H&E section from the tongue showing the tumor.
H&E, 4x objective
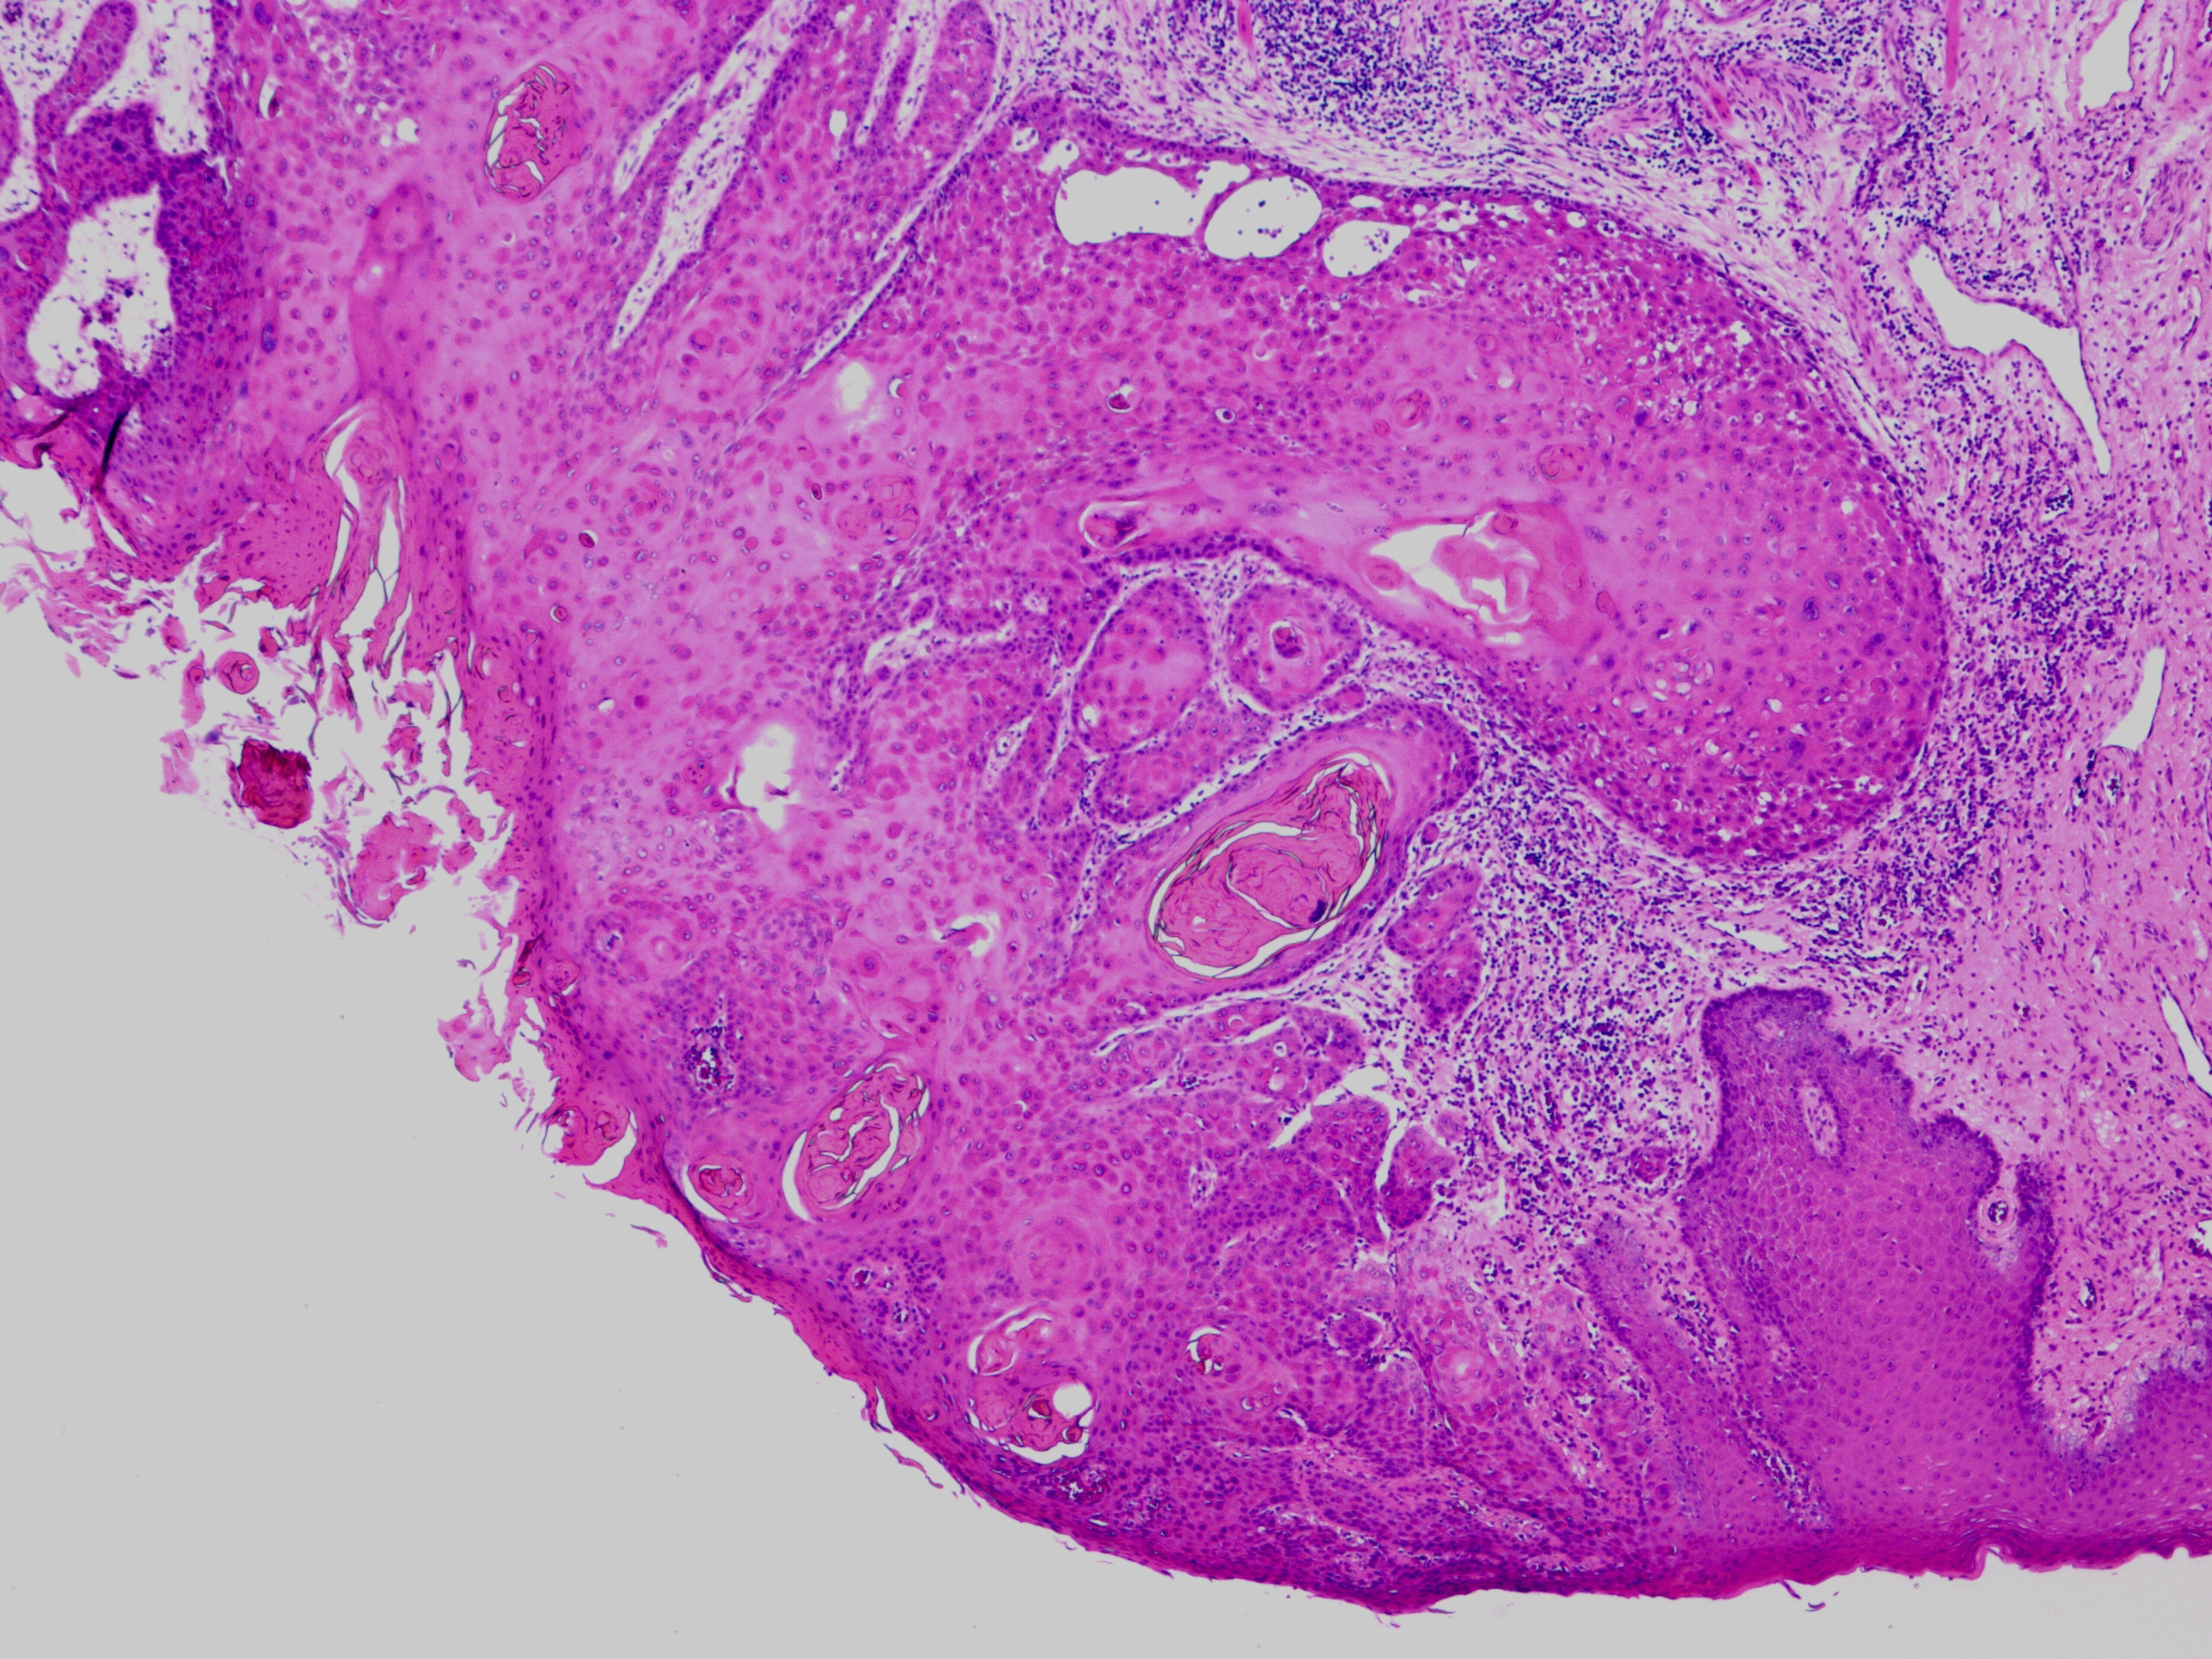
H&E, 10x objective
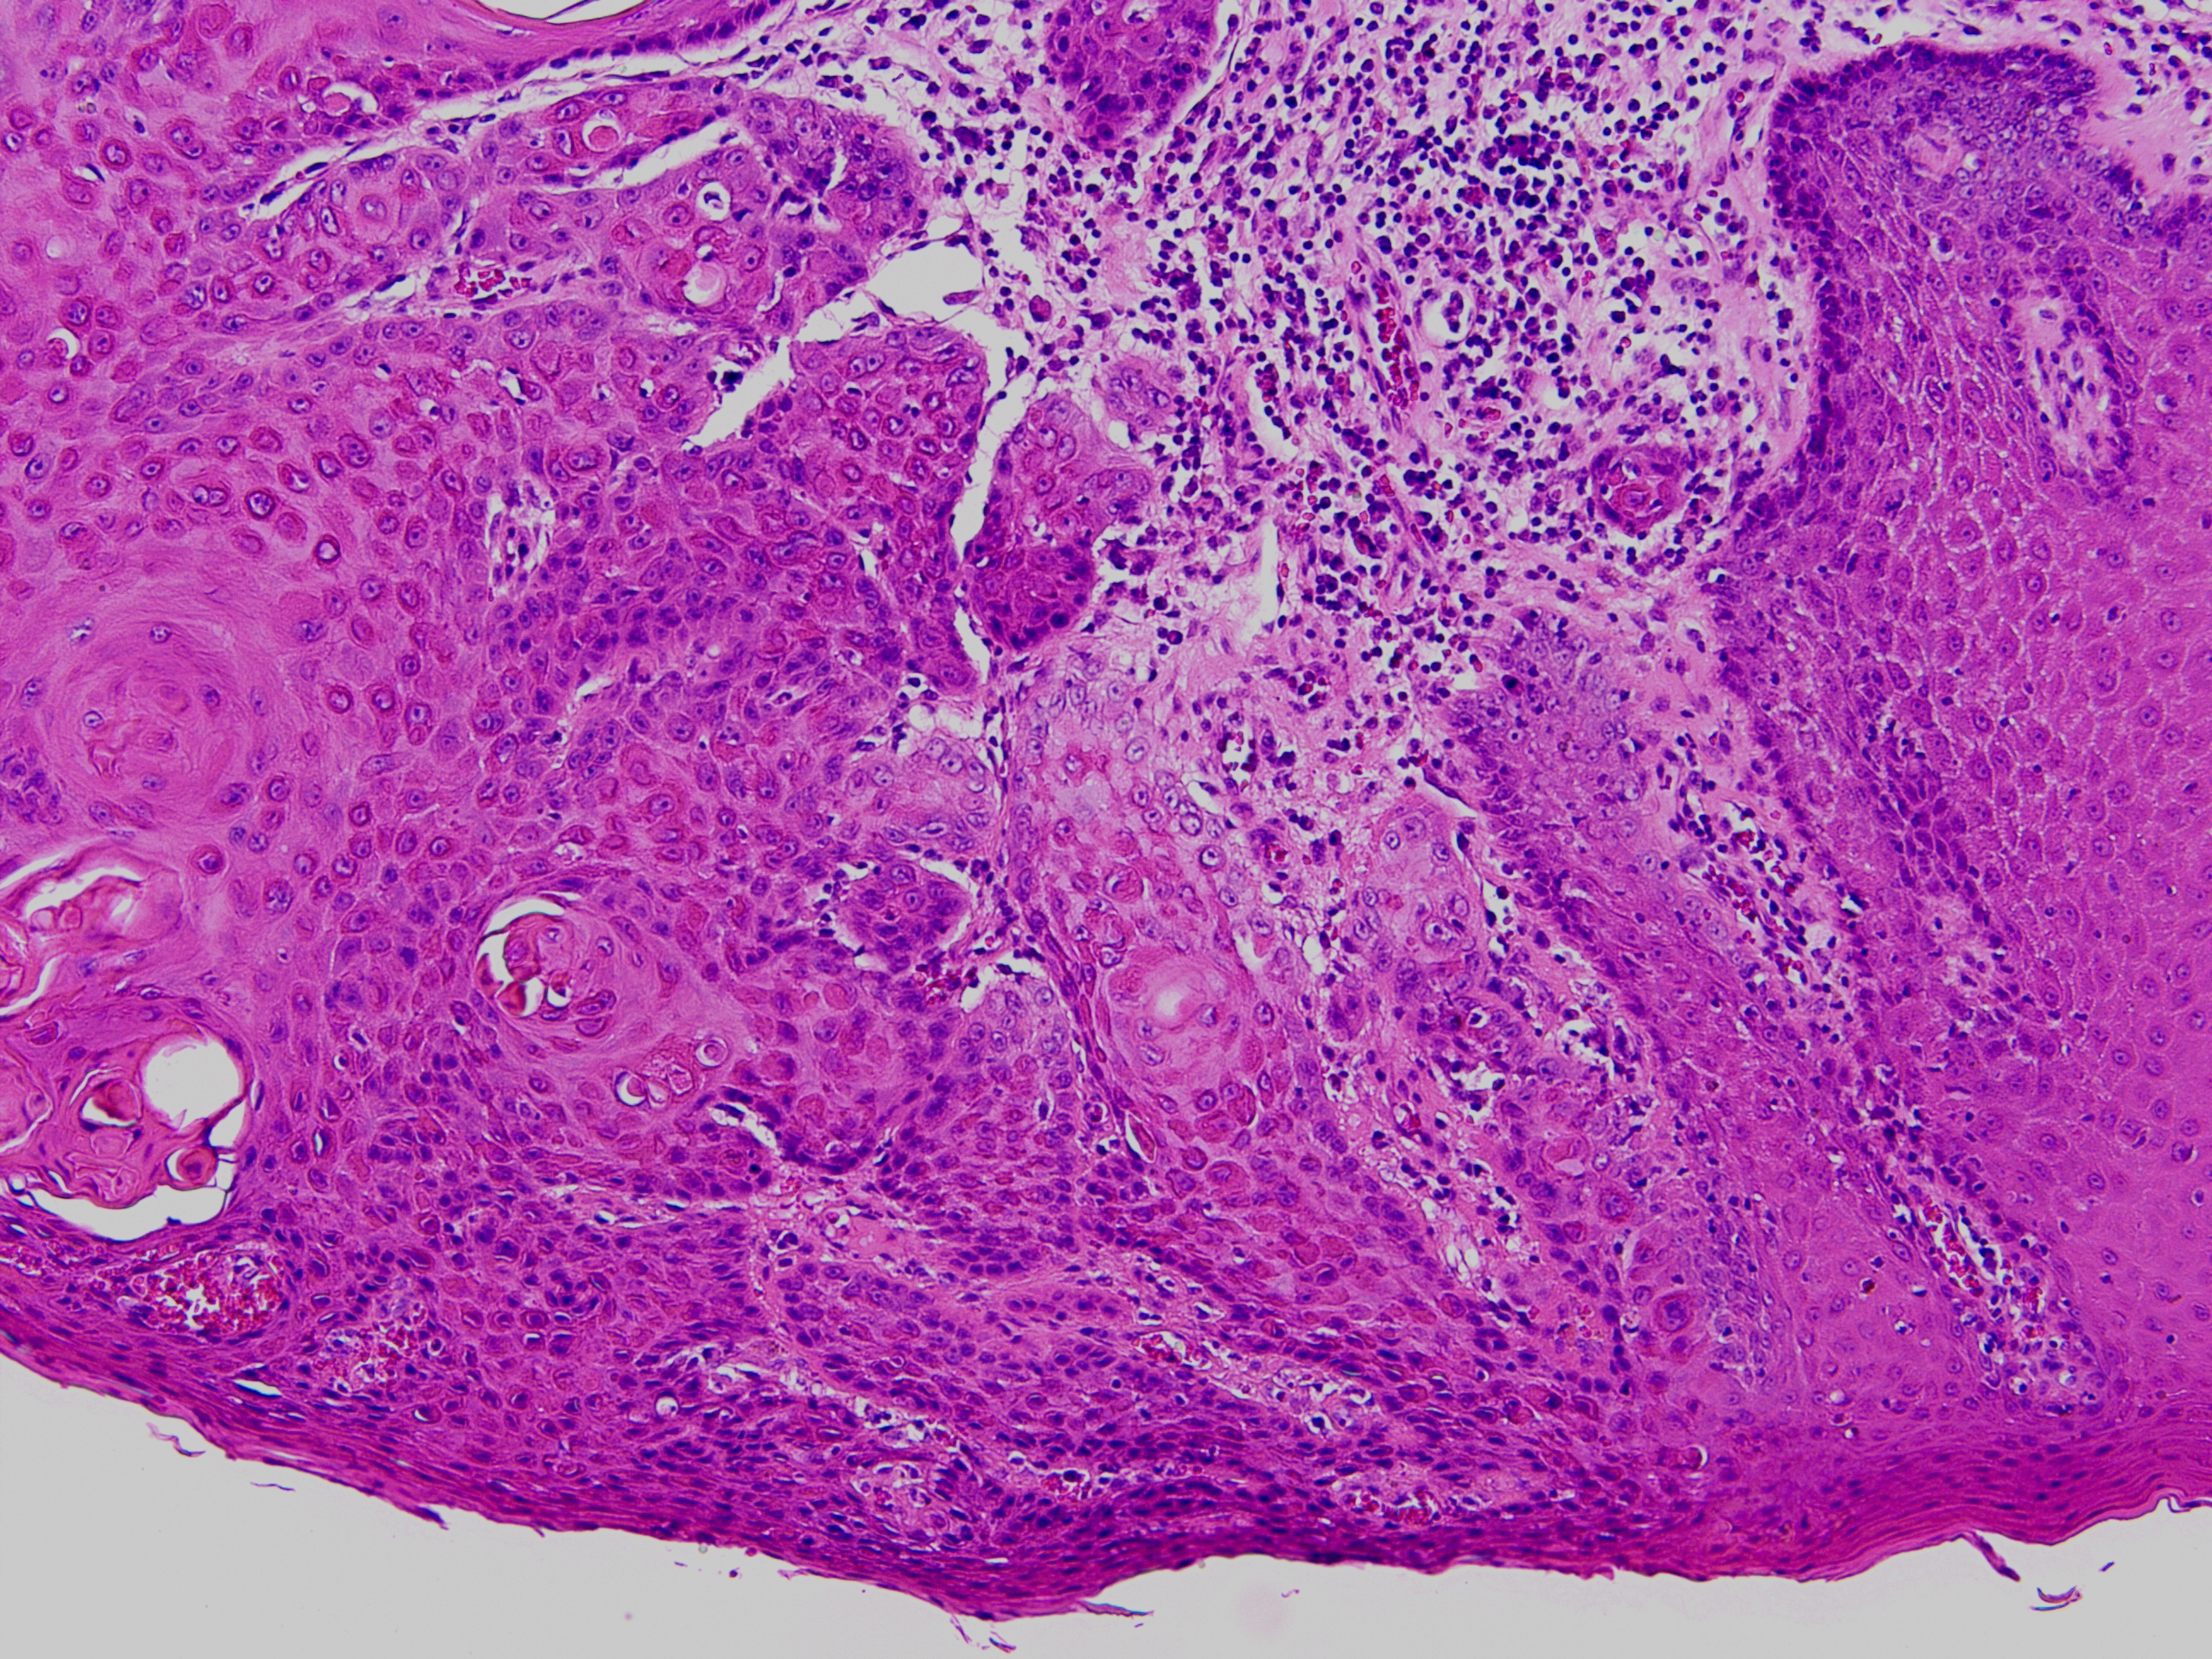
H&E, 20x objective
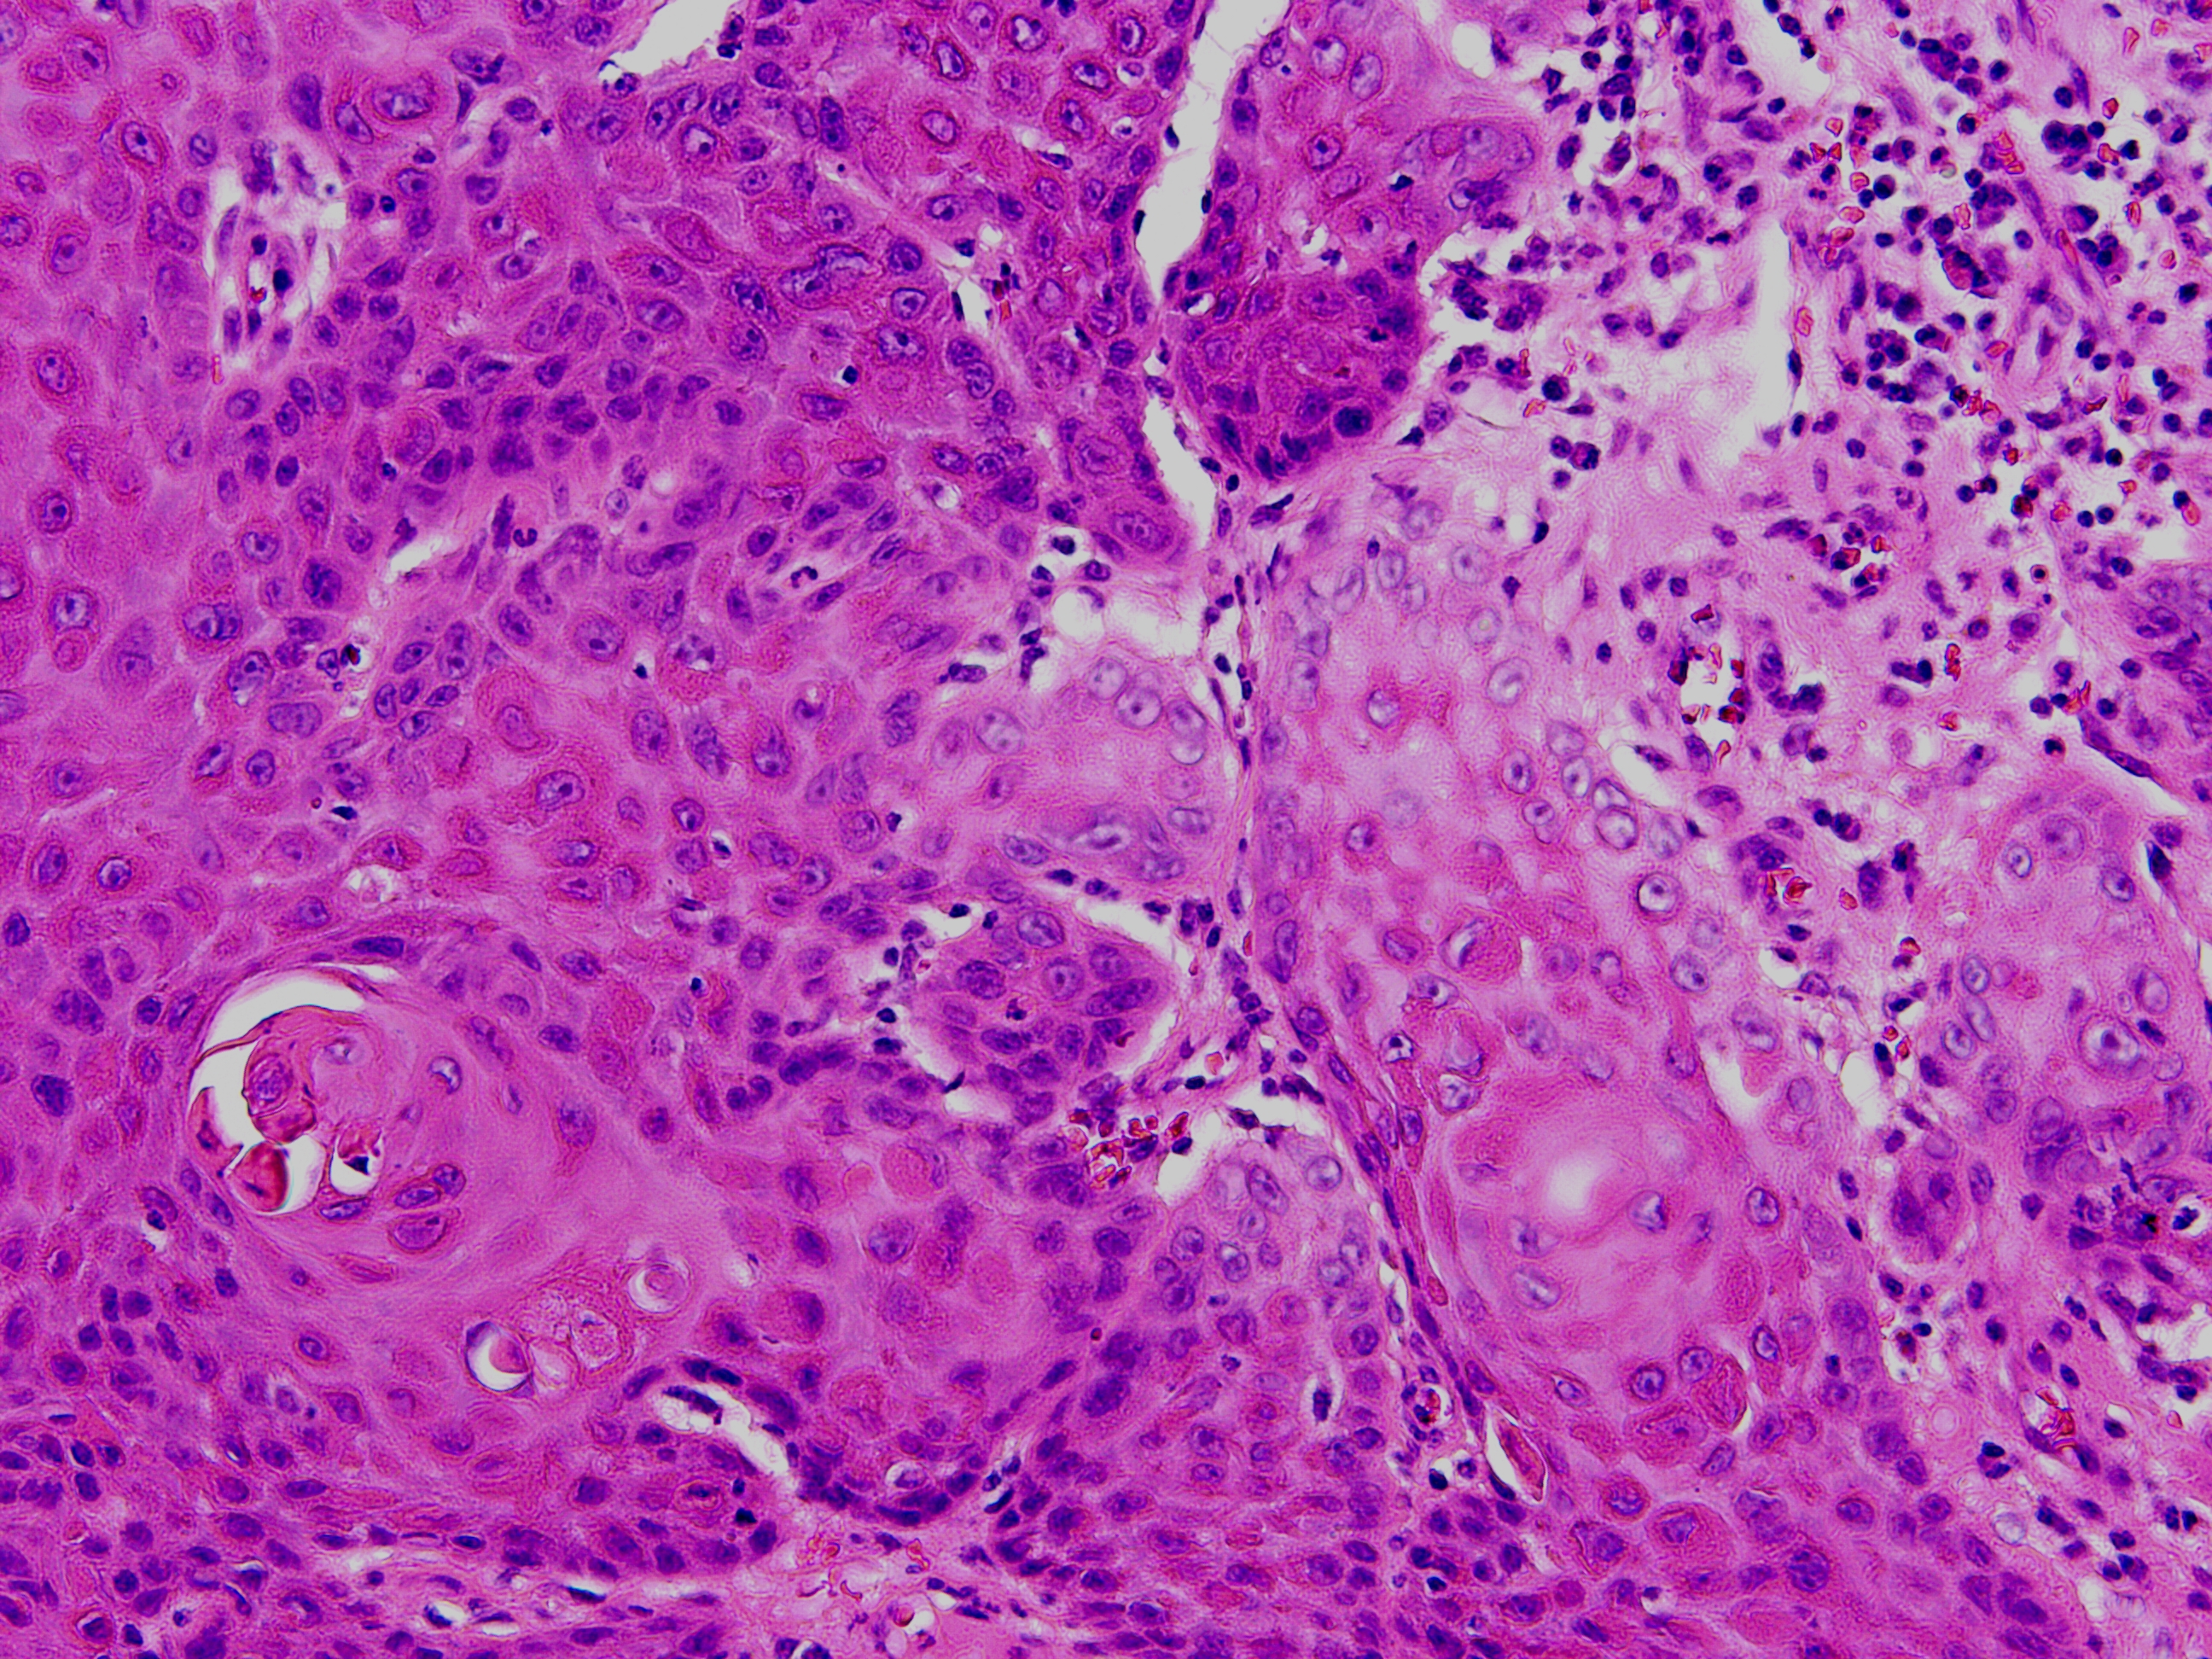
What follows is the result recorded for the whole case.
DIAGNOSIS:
Well differentiated oral squamous cell carcinoma.